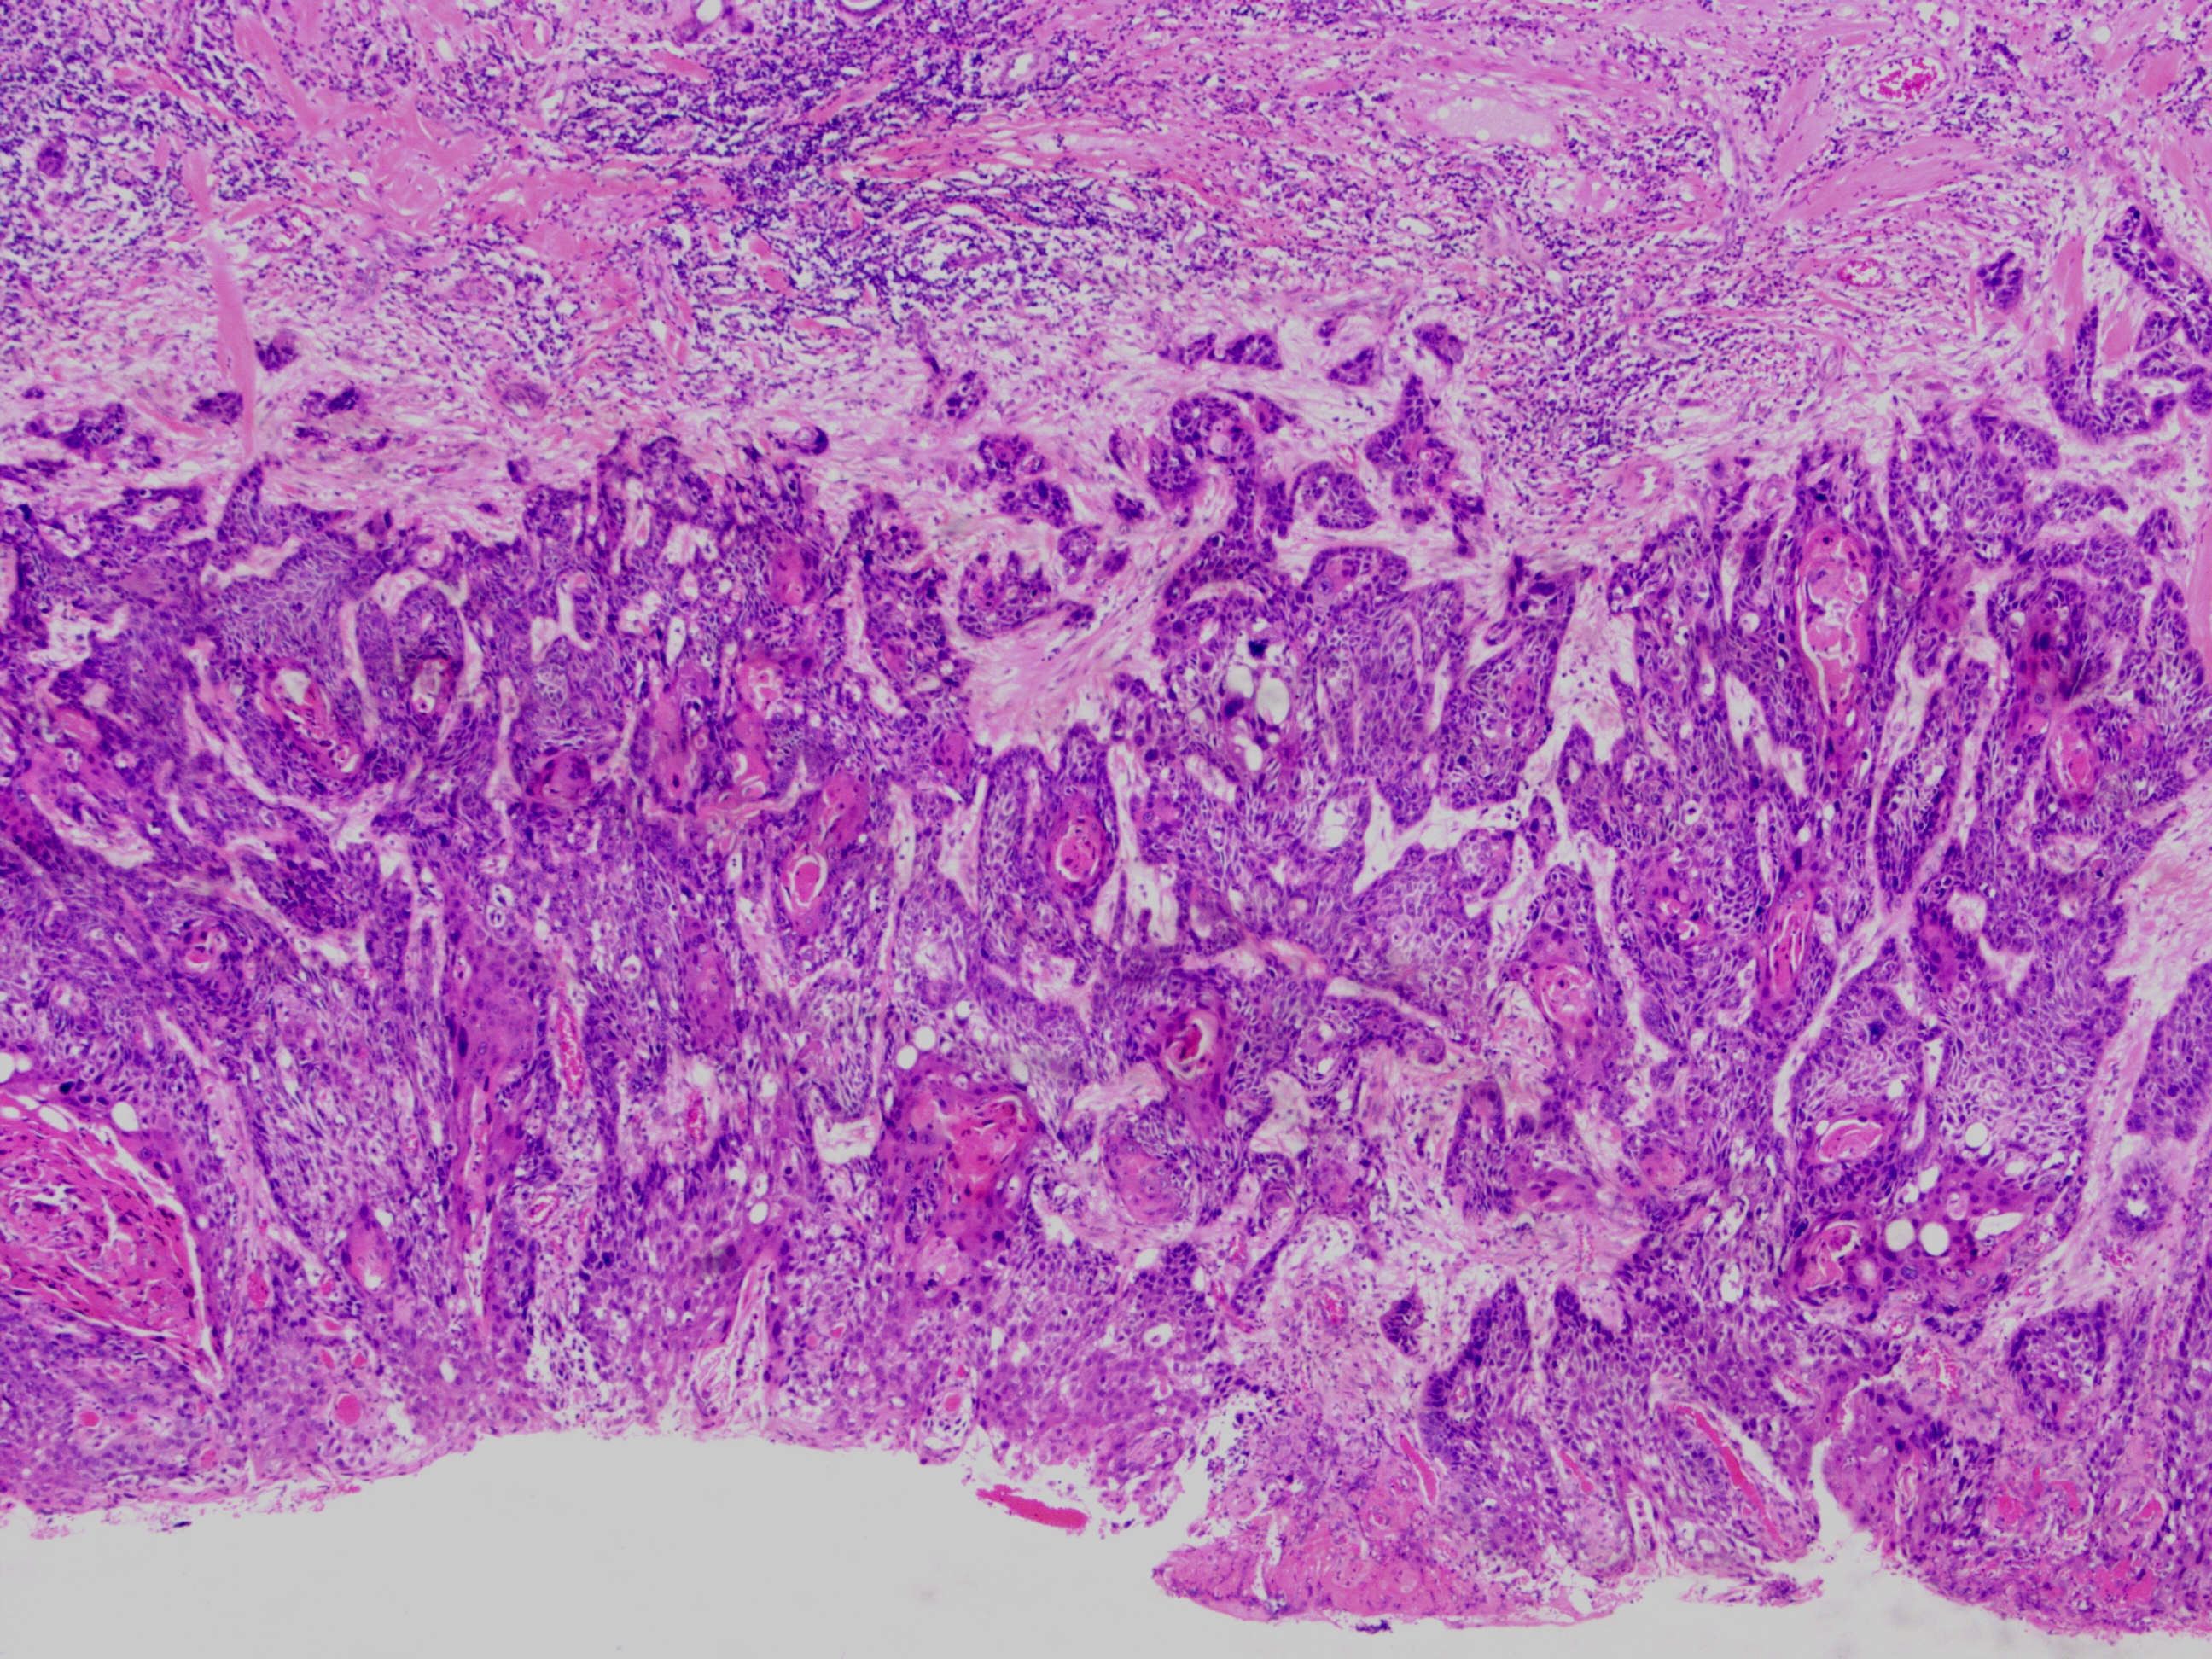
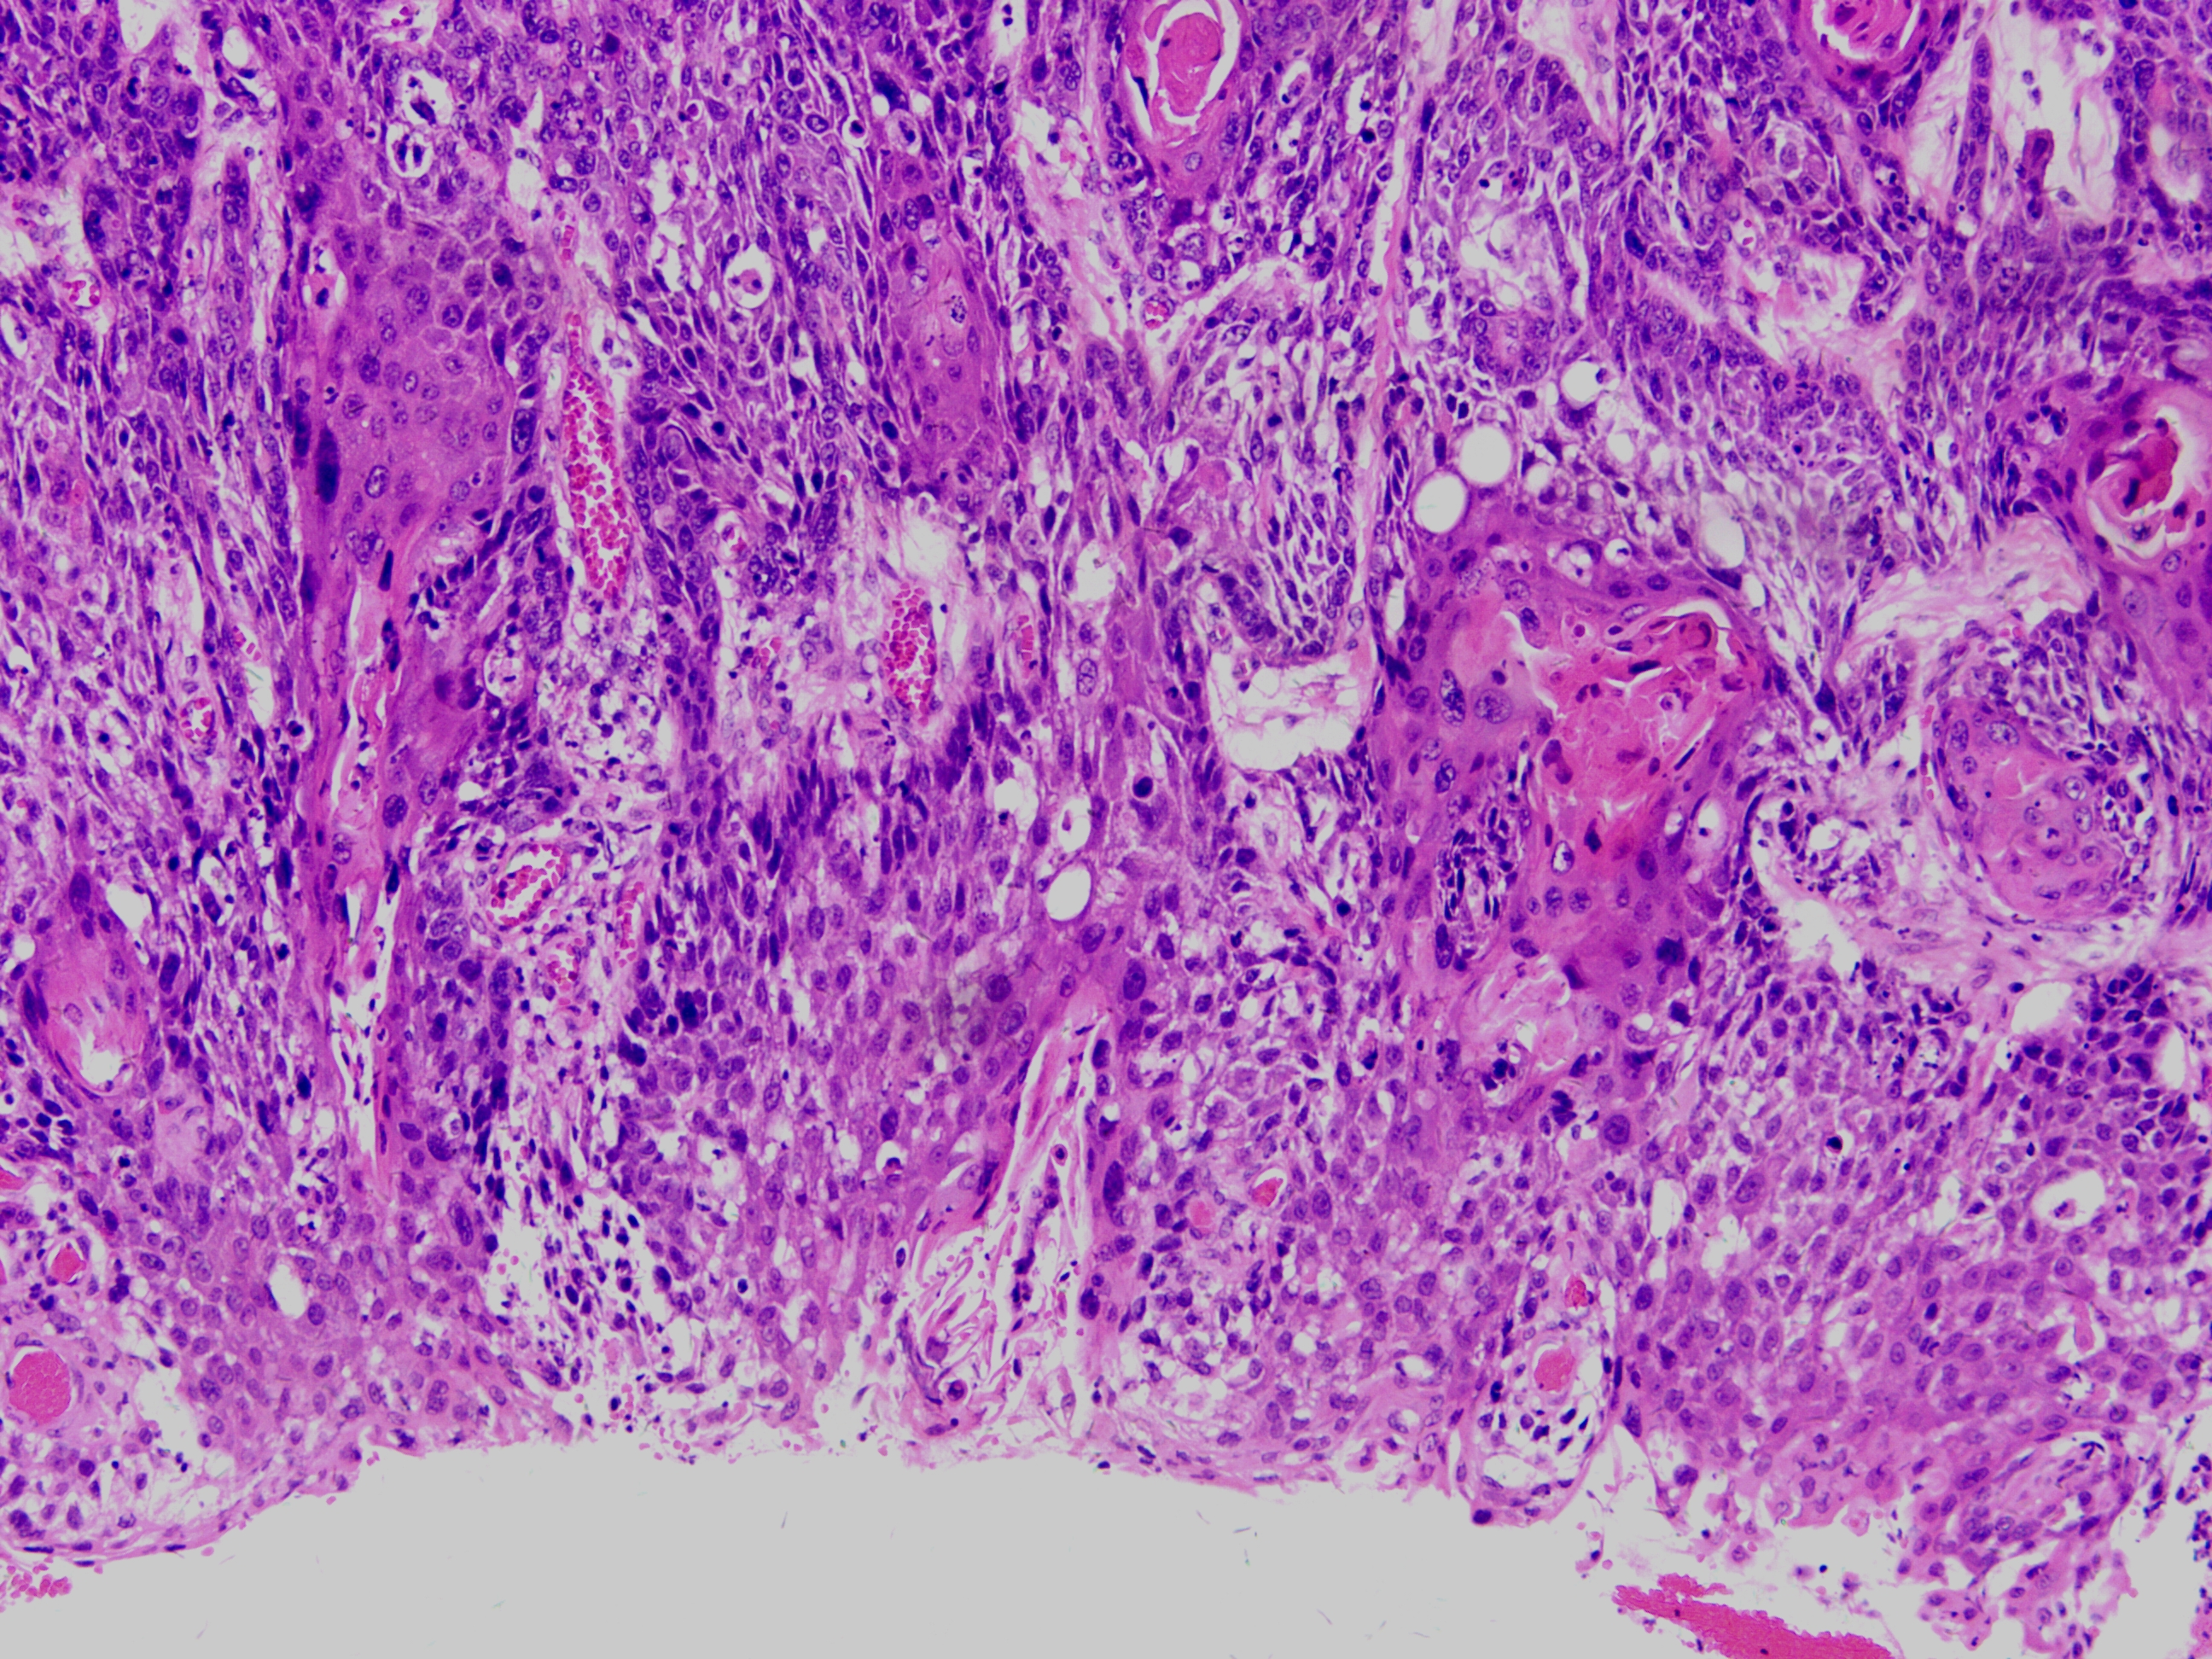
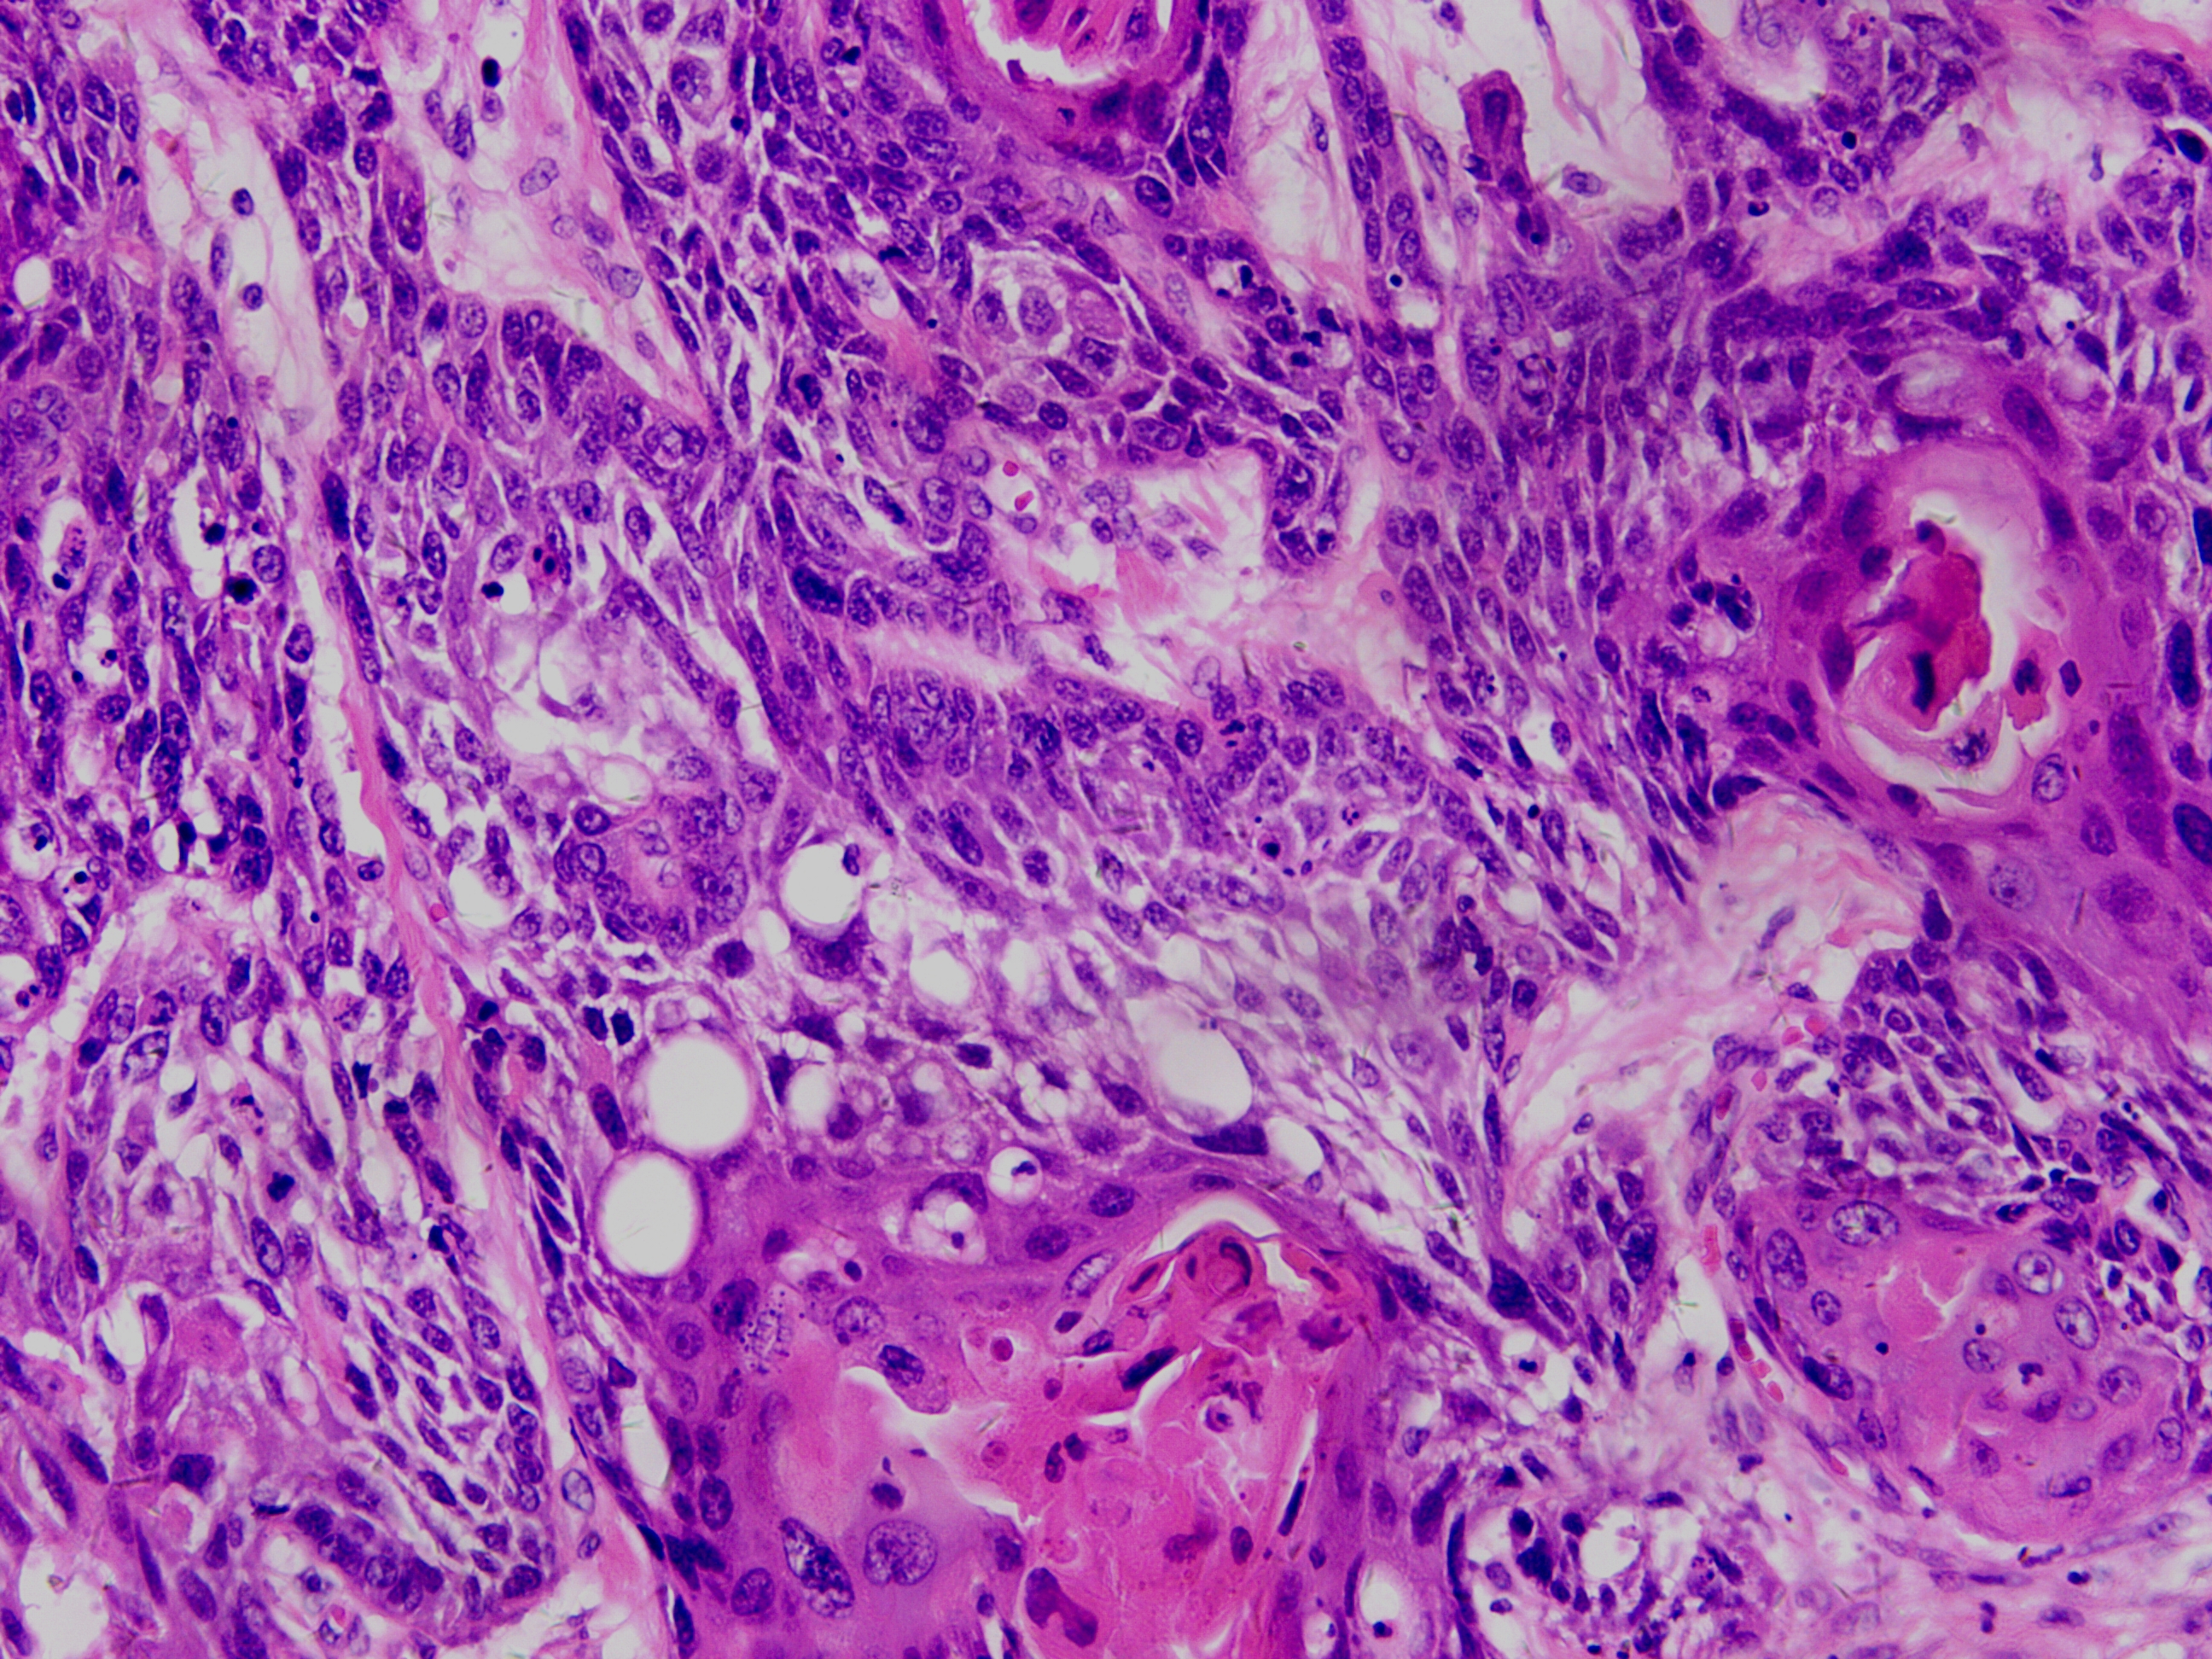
Histology of a lesion of the gingiva or jaw (H&E). The pathologist photographed the central part of the tumor at total magnifications of 40×, 100× and 200×, in that order.
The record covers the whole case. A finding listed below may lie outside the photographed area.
The diagnosis is poorly differentiated squamous cell carcinoma of the gingiva or jaw. The record also documents perineural invasion (PNI). There is no record of intravascular tumor emboli. The surgical margin was negative.